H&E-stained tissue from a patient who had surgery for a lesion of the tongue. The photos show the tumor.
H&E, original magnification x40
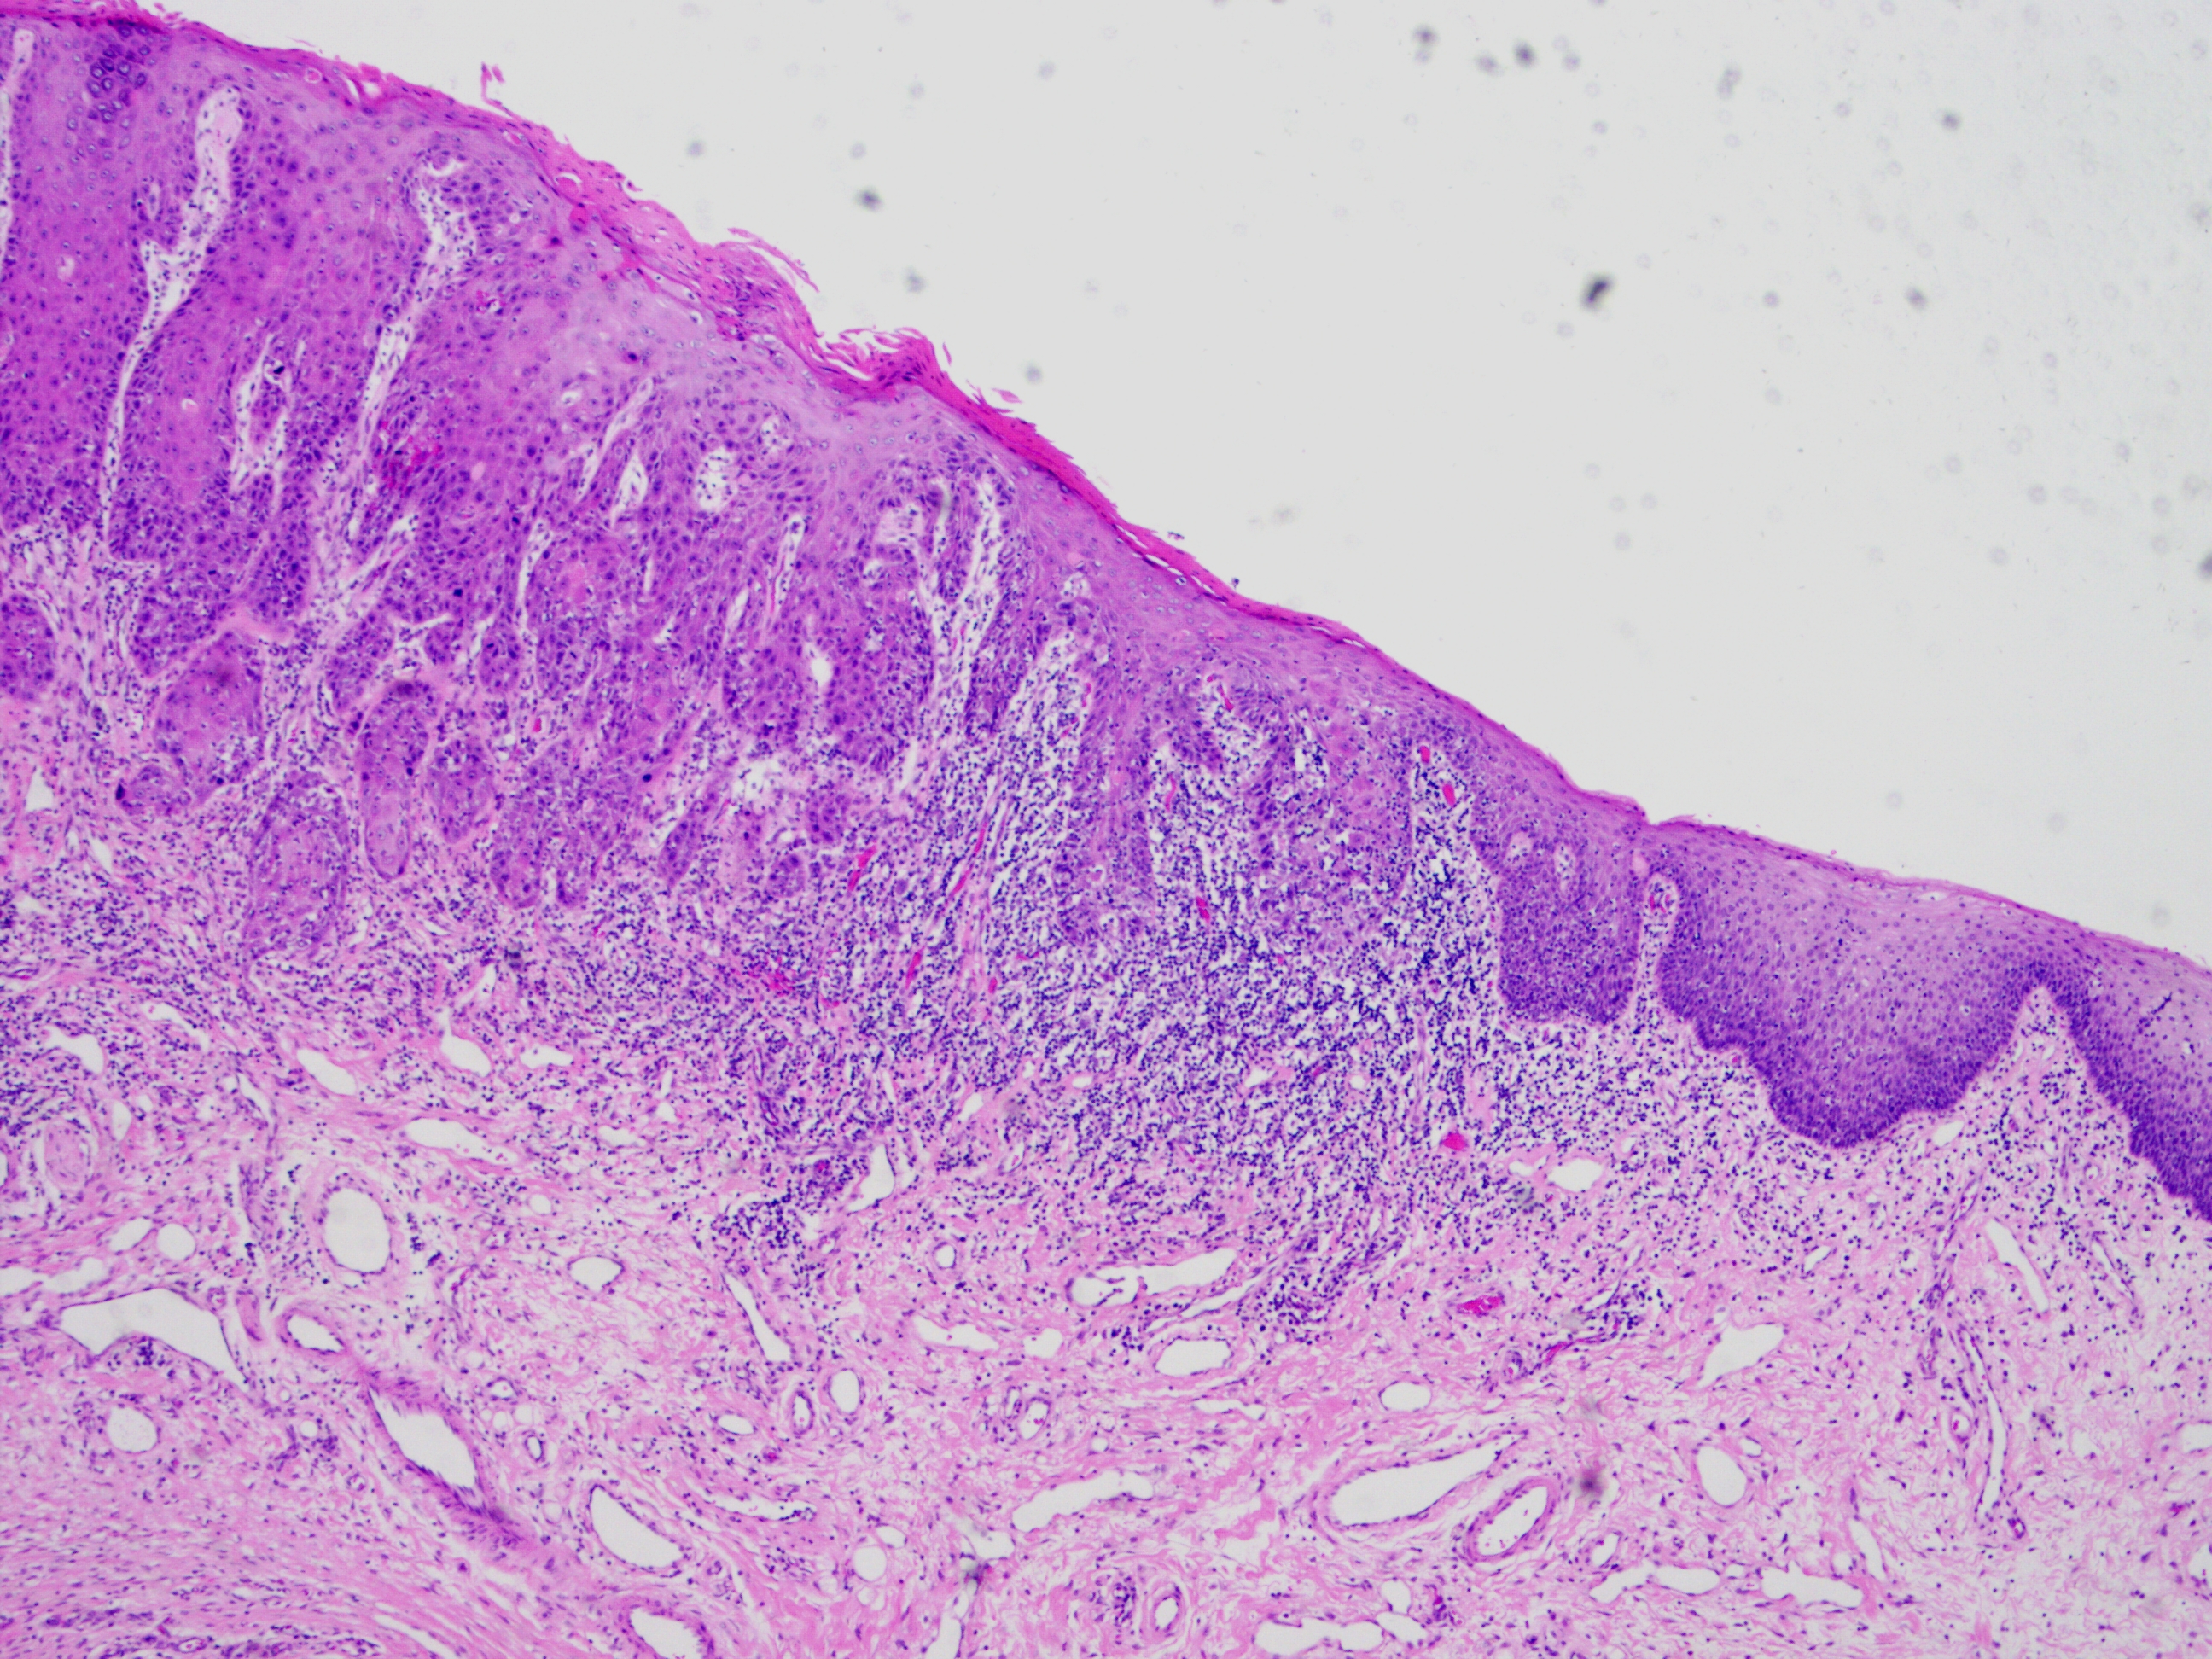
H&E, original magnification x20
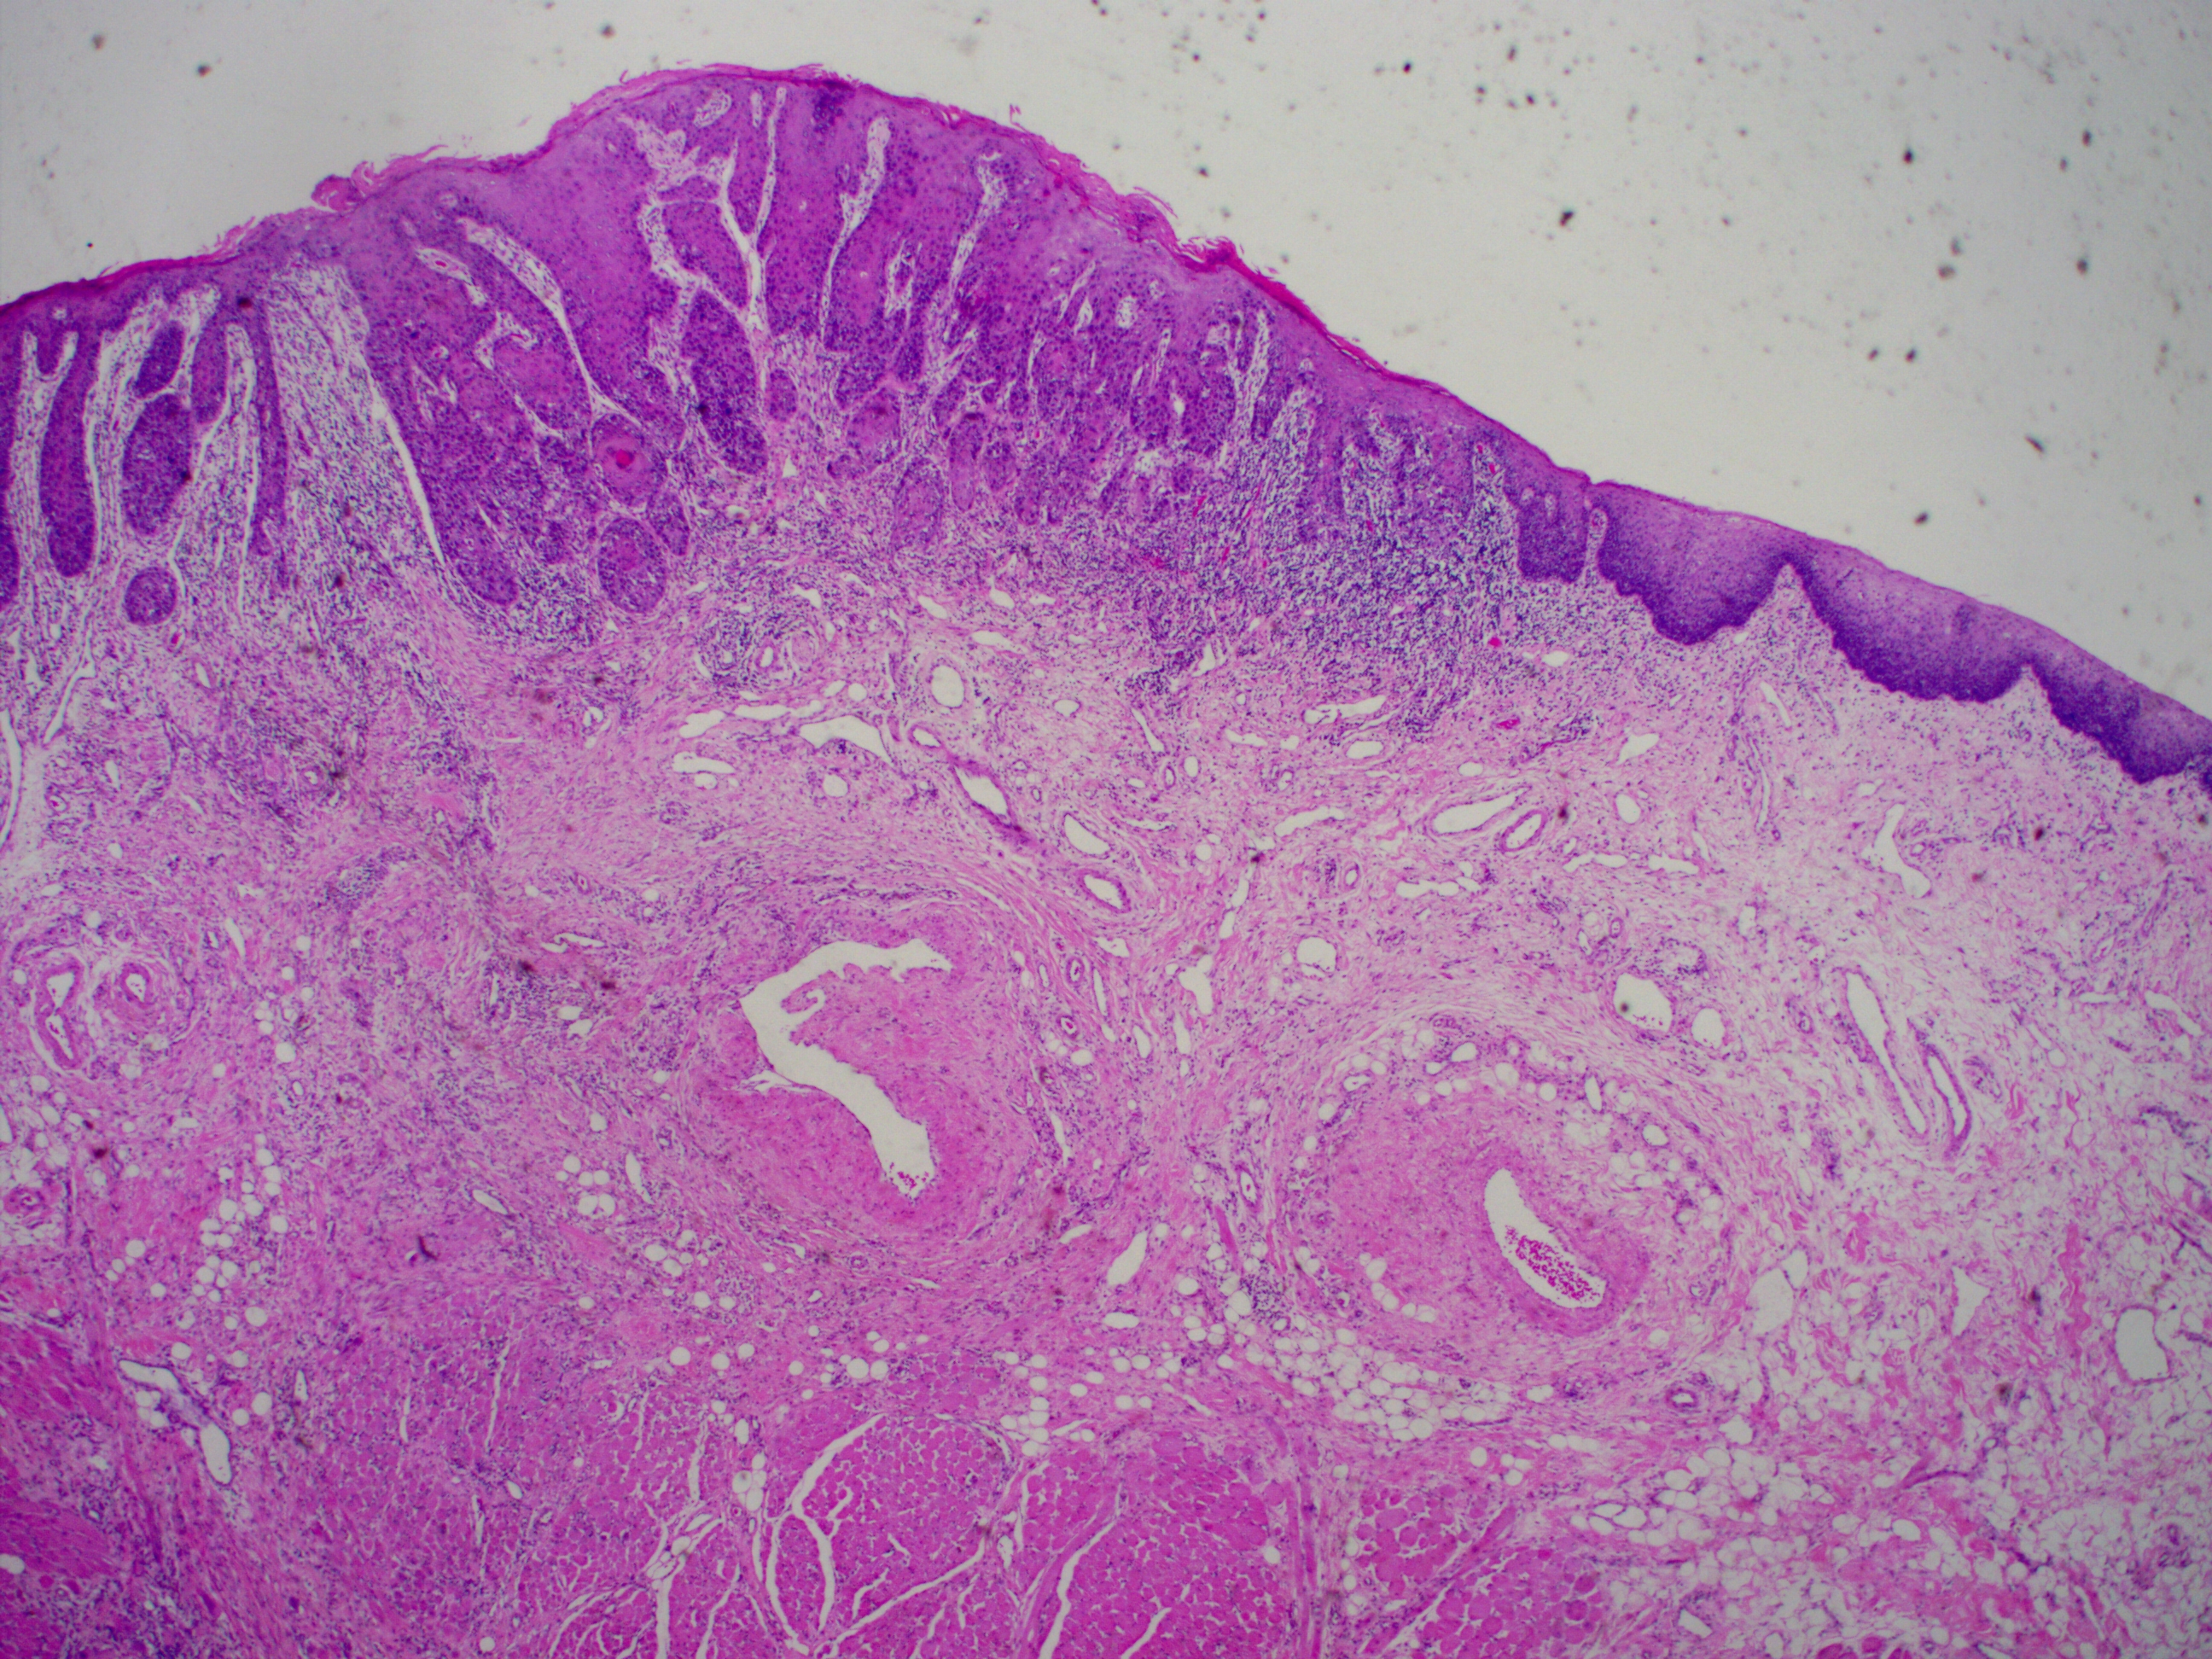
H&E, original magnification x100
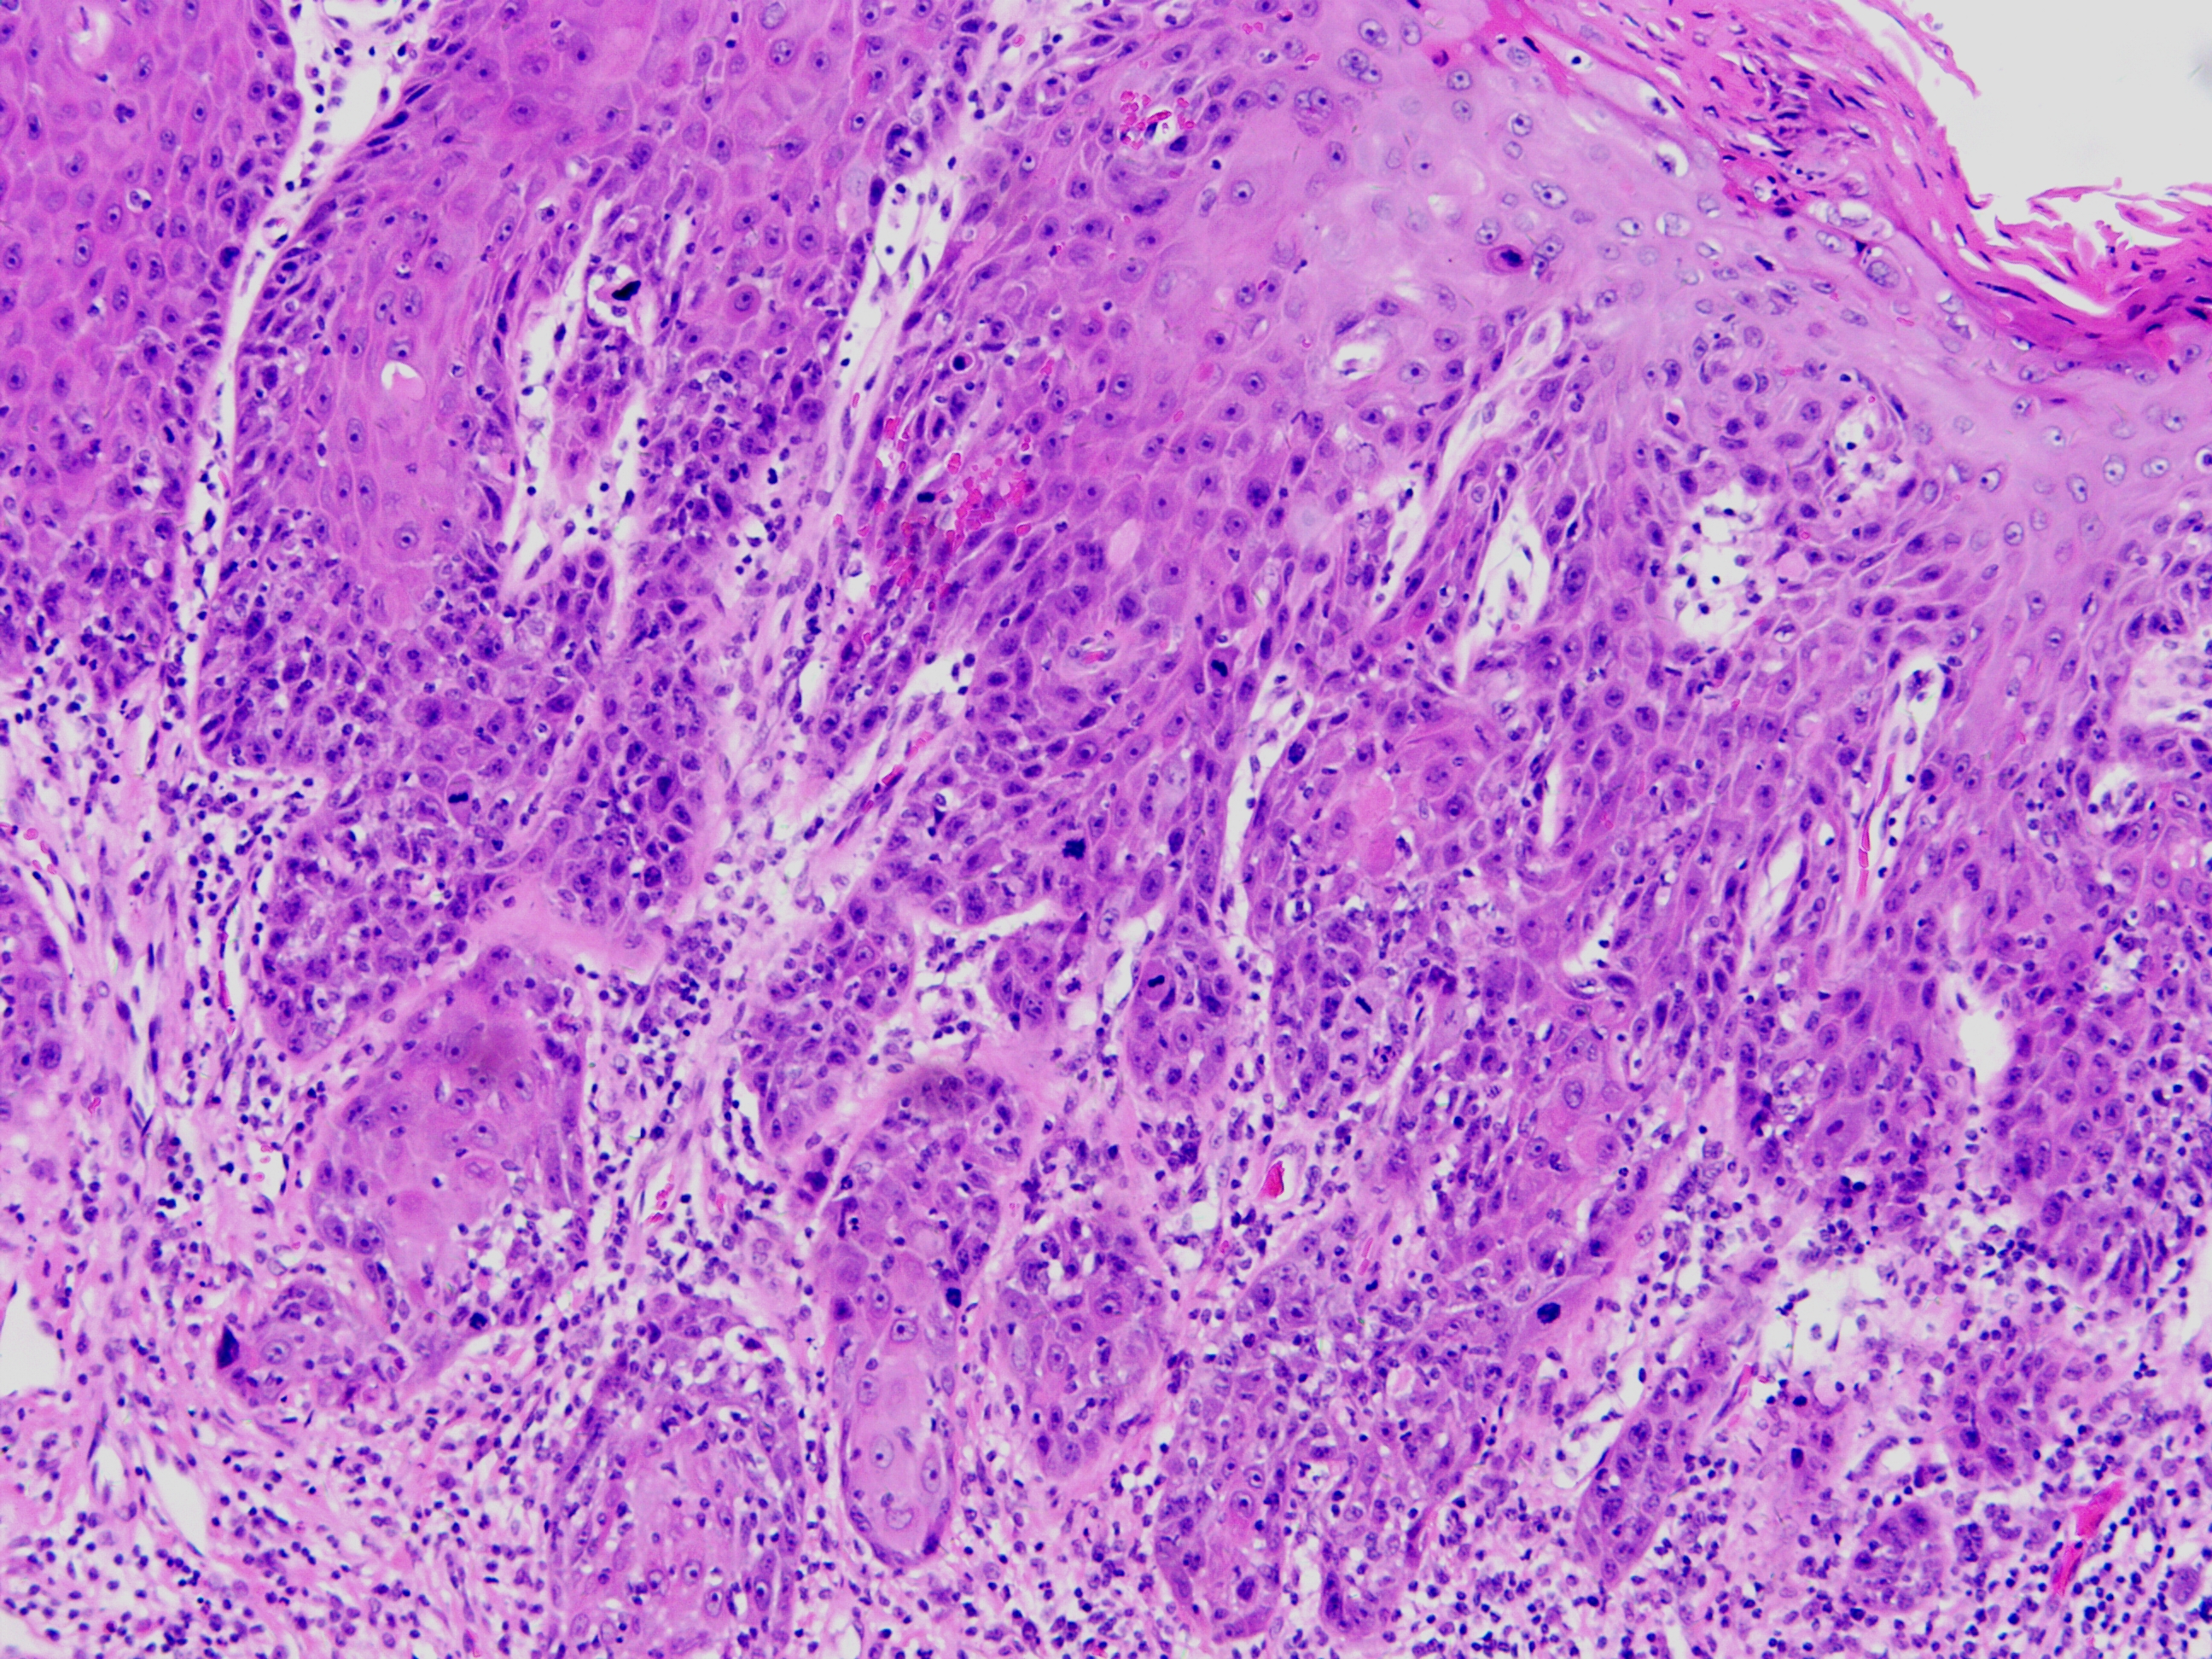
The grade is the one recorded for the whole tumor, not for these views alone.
The tumor was diagnosed as well differentiated squamous cell carcinoma (G1).